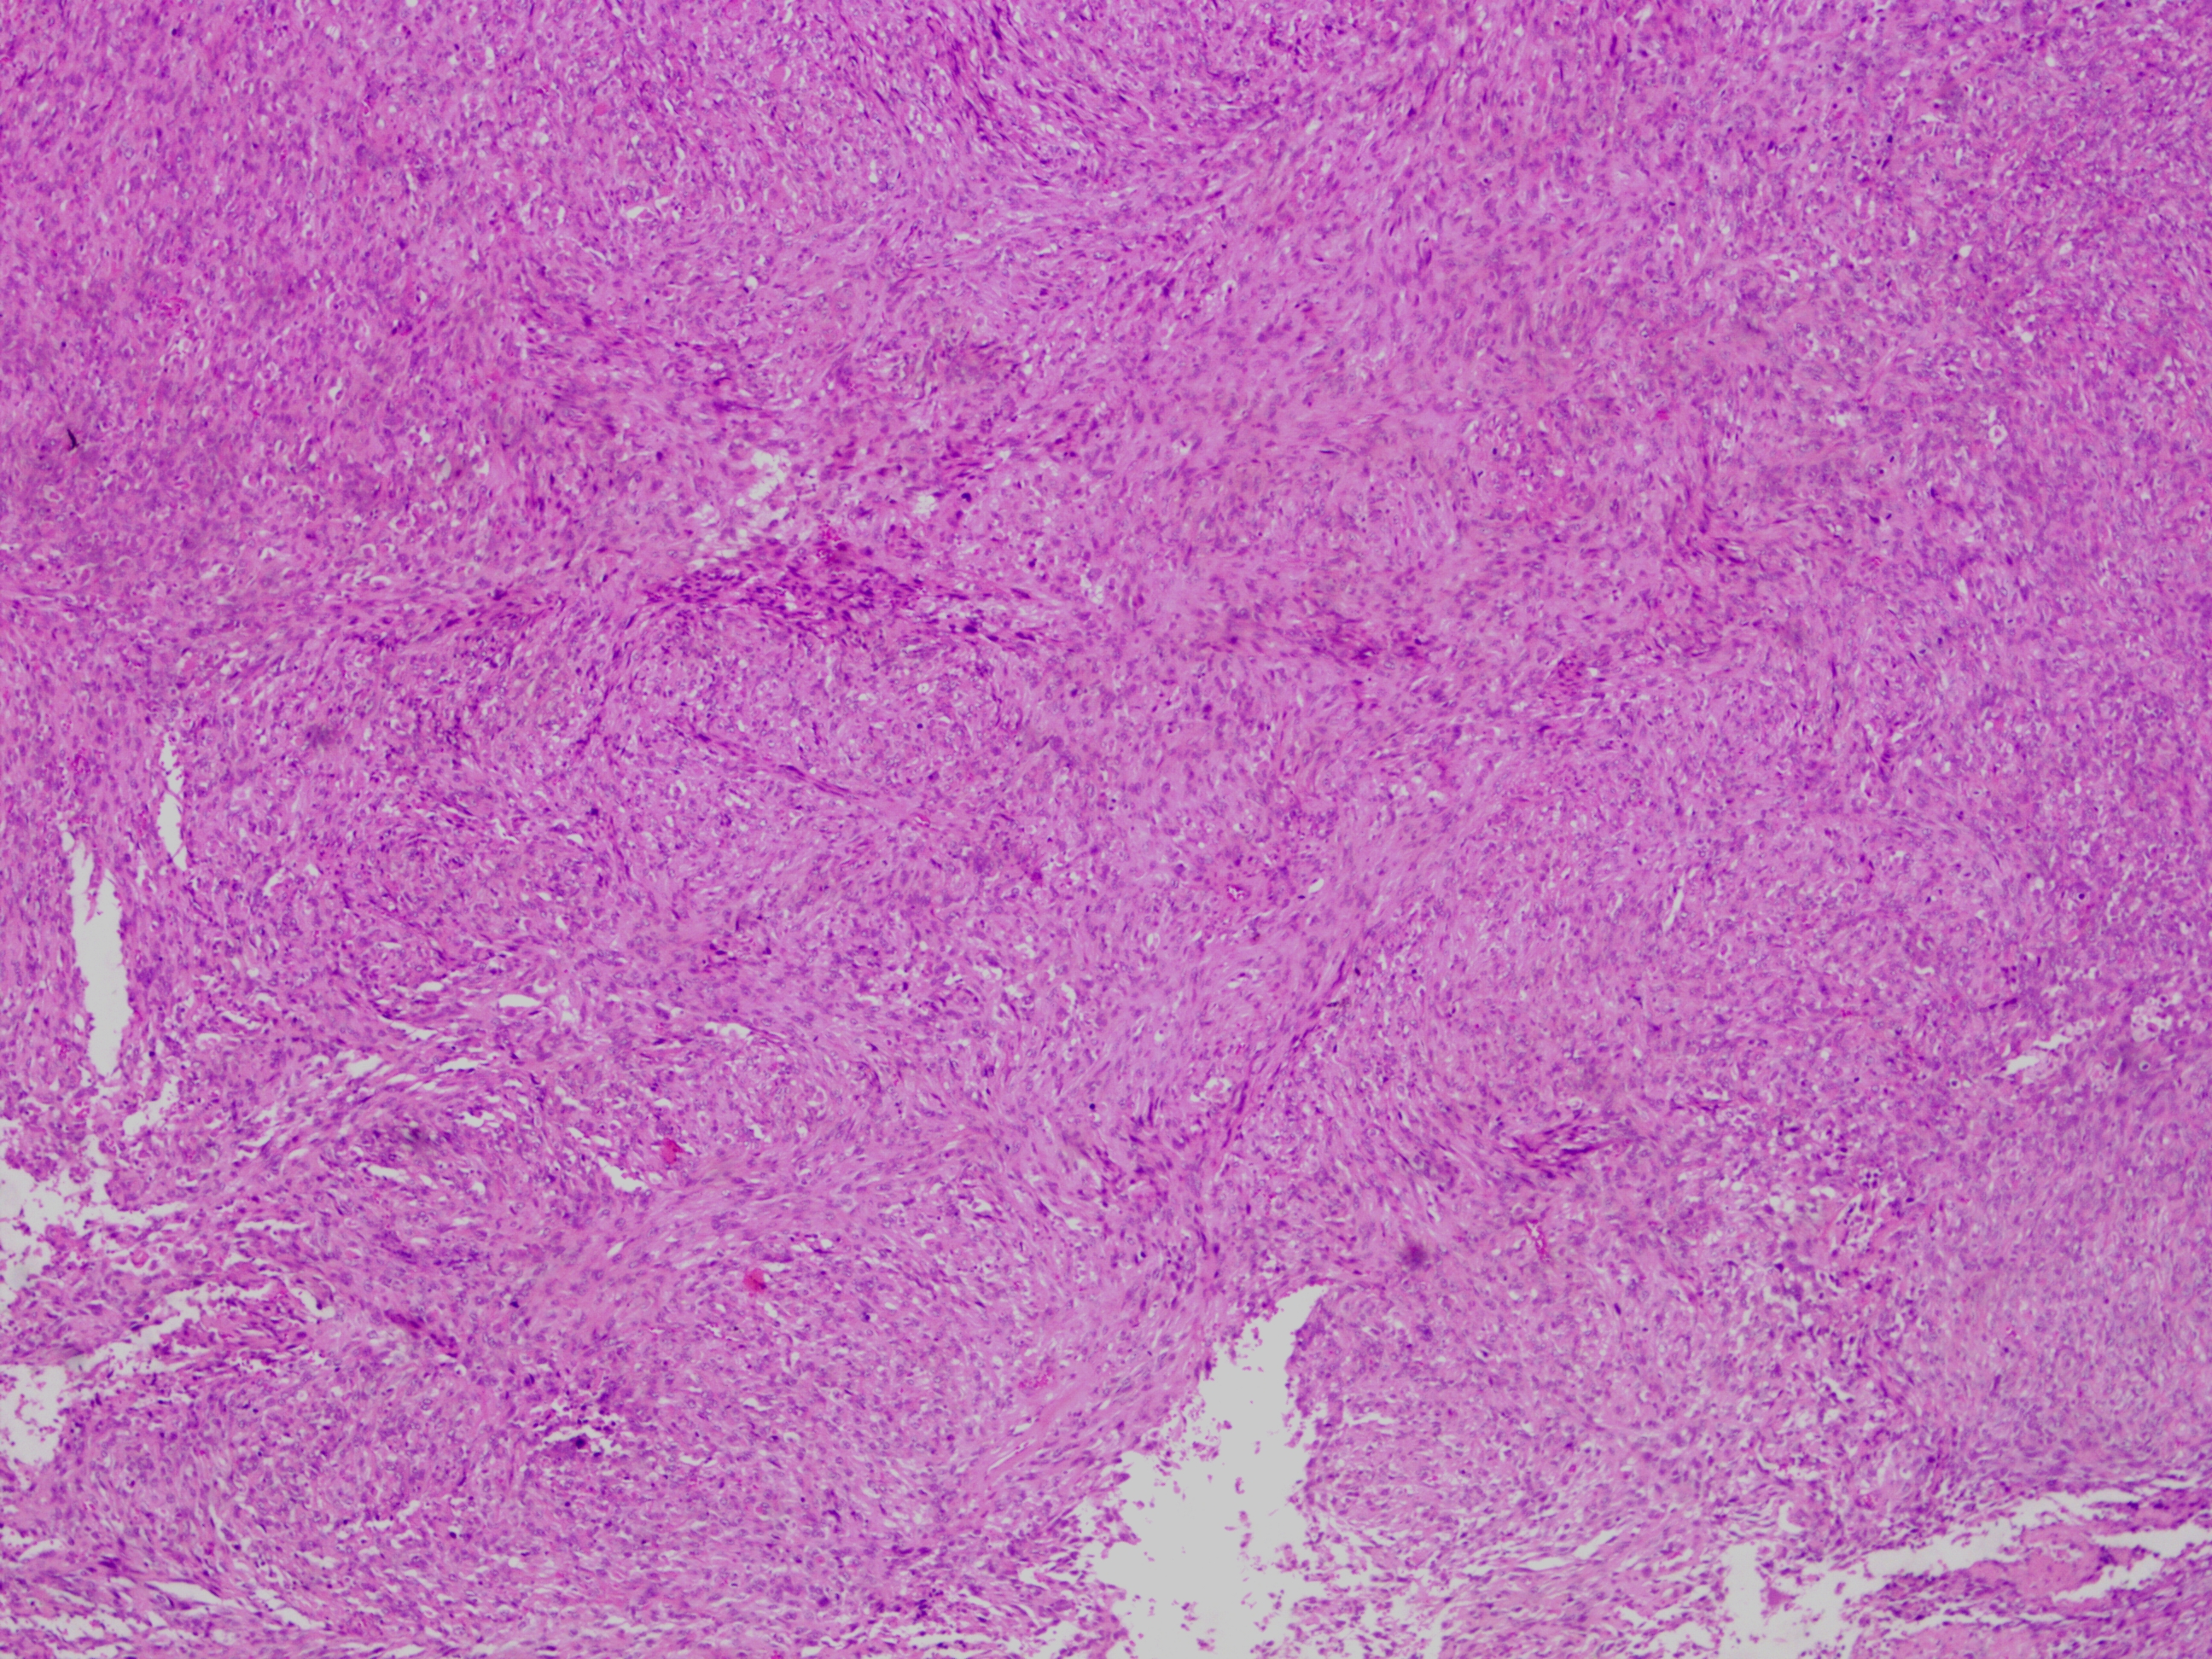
Figure 1. H&E, ×40.
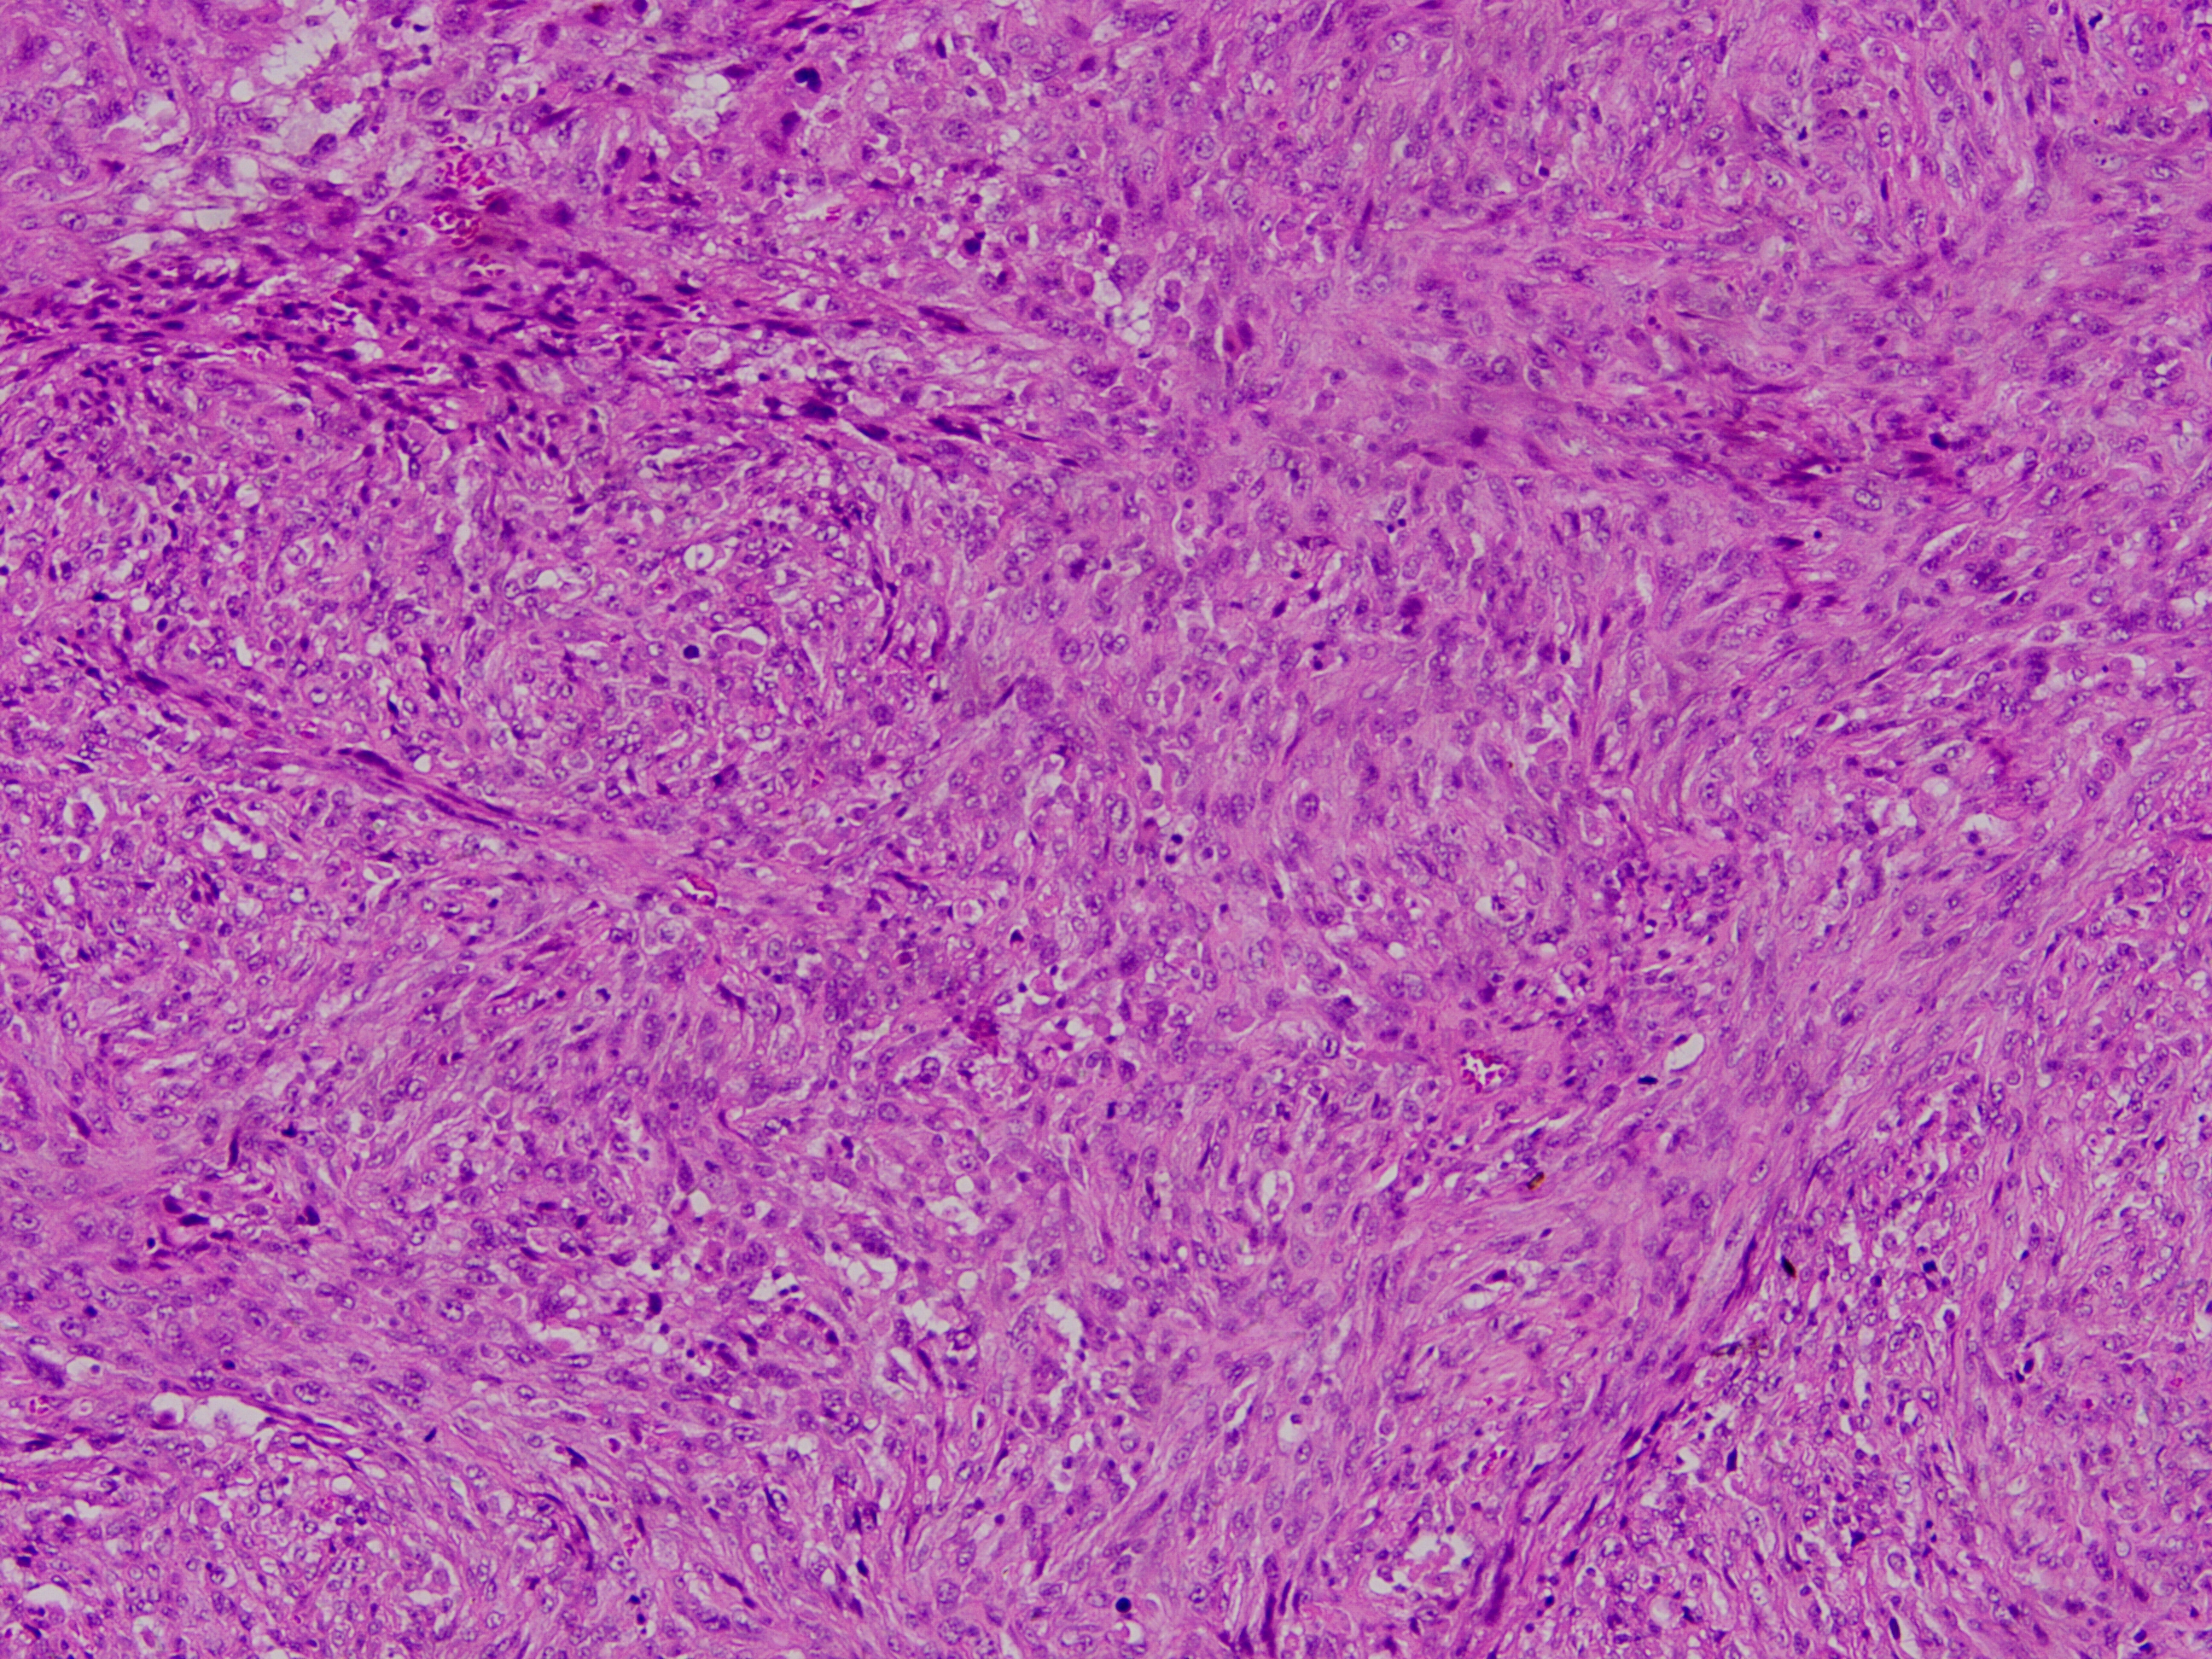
Figure 2. H&E, ×100.
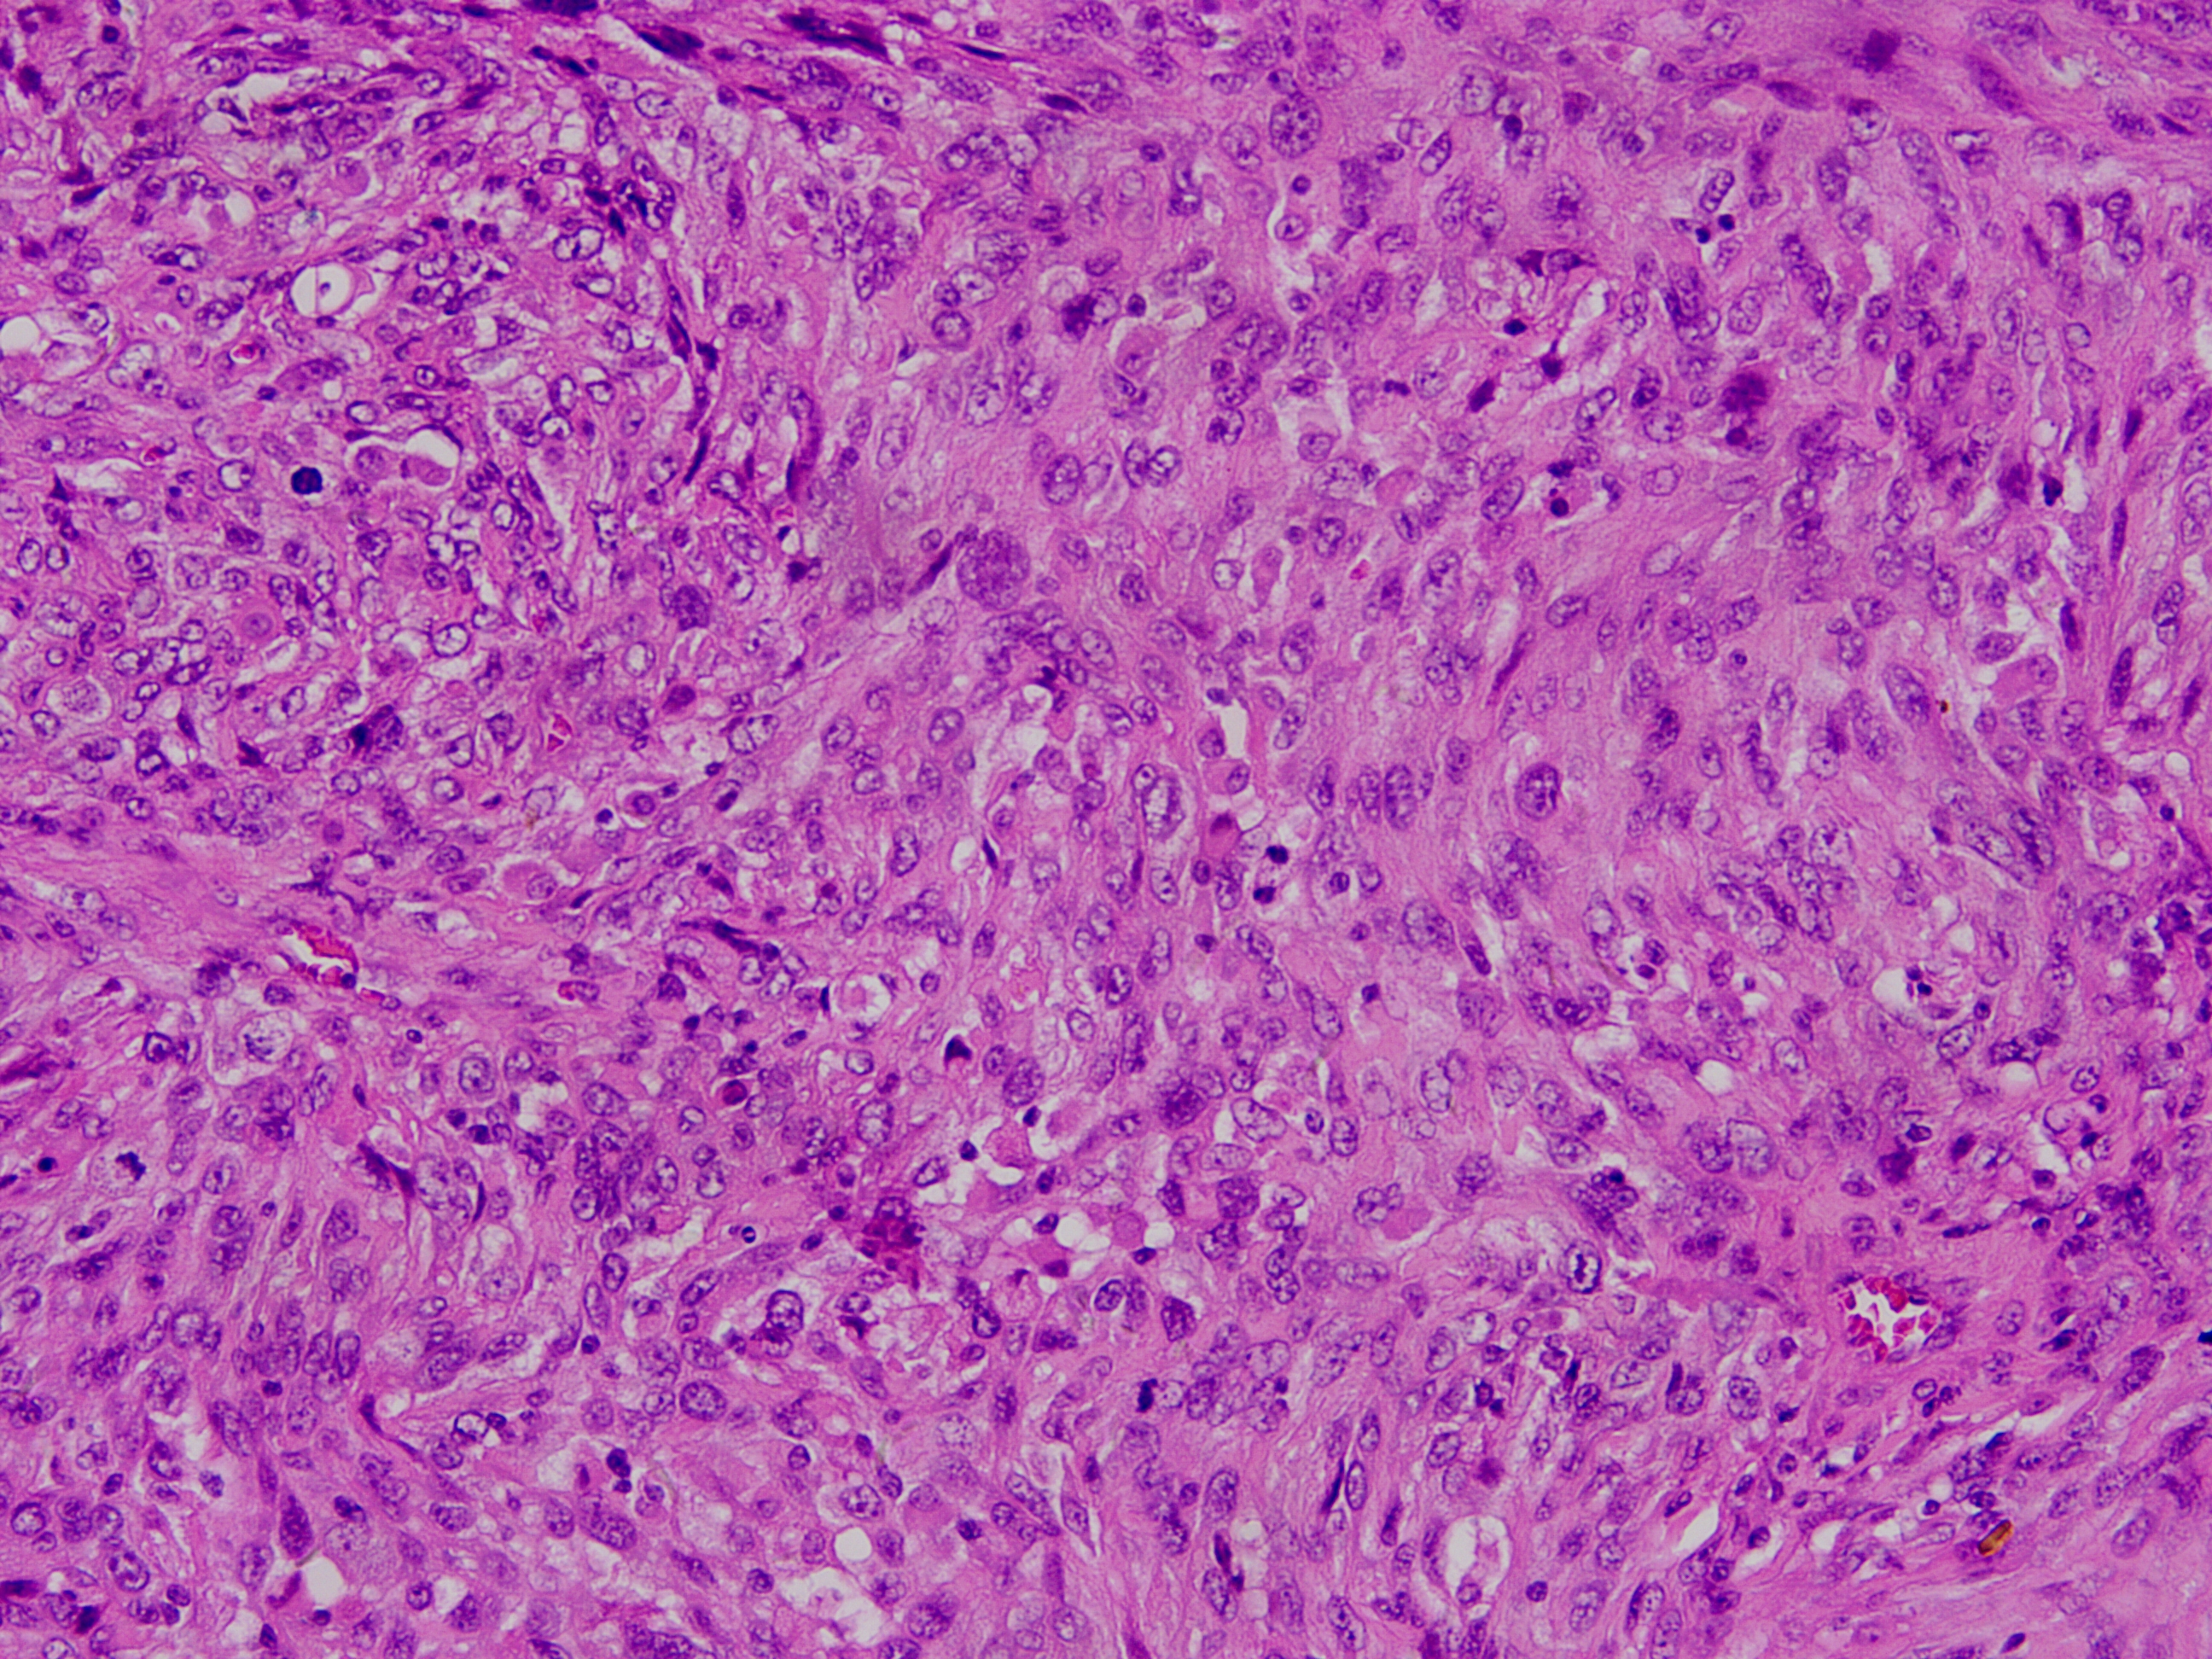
Figure 3. H&E, ×200.
Hematoxylin and eosin section from the gingiva or jaw, with the center of the lesion photographed through the microscope.
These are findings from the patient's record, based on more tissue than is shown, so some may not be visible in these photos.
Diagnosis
Squamous cell carcinoma (SCC), poorly differentiated.
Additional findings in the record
The patient's record lists perineural invasion and lymph node metastasis. There is no record of vascular invasion. The record gives the resection margin as clear of tumor.